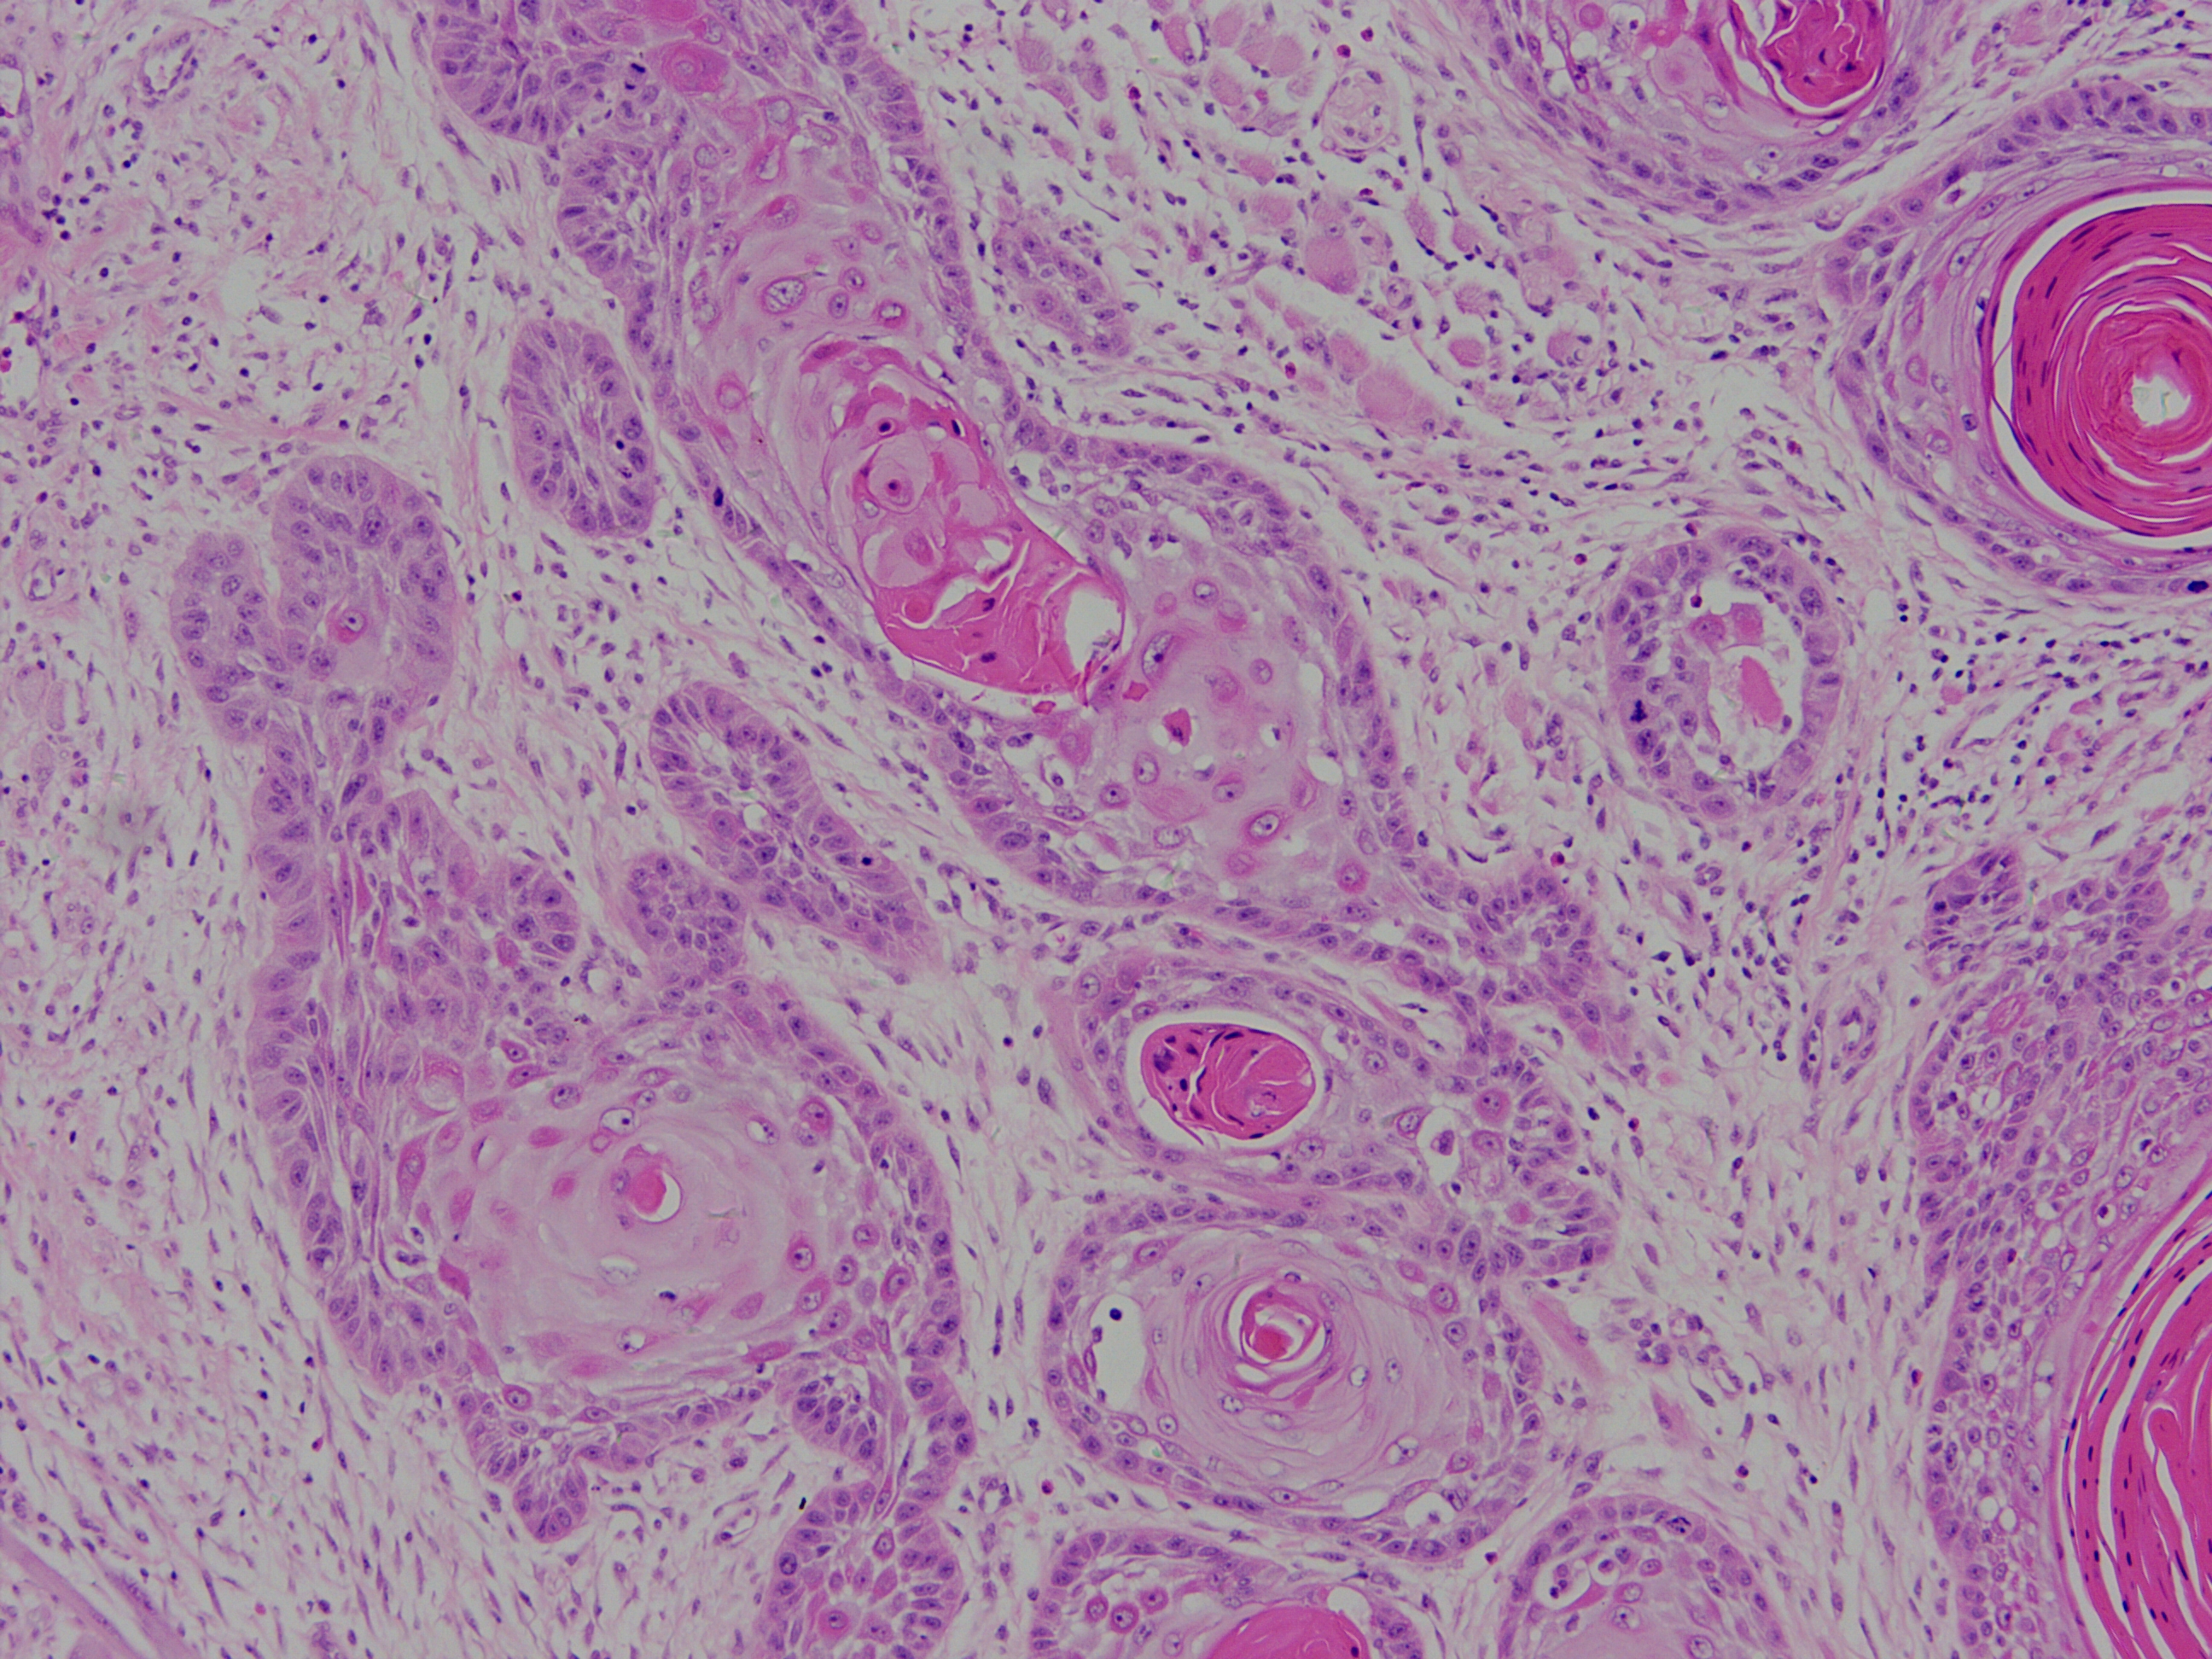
Image 1: H&E stain, 10x objective.
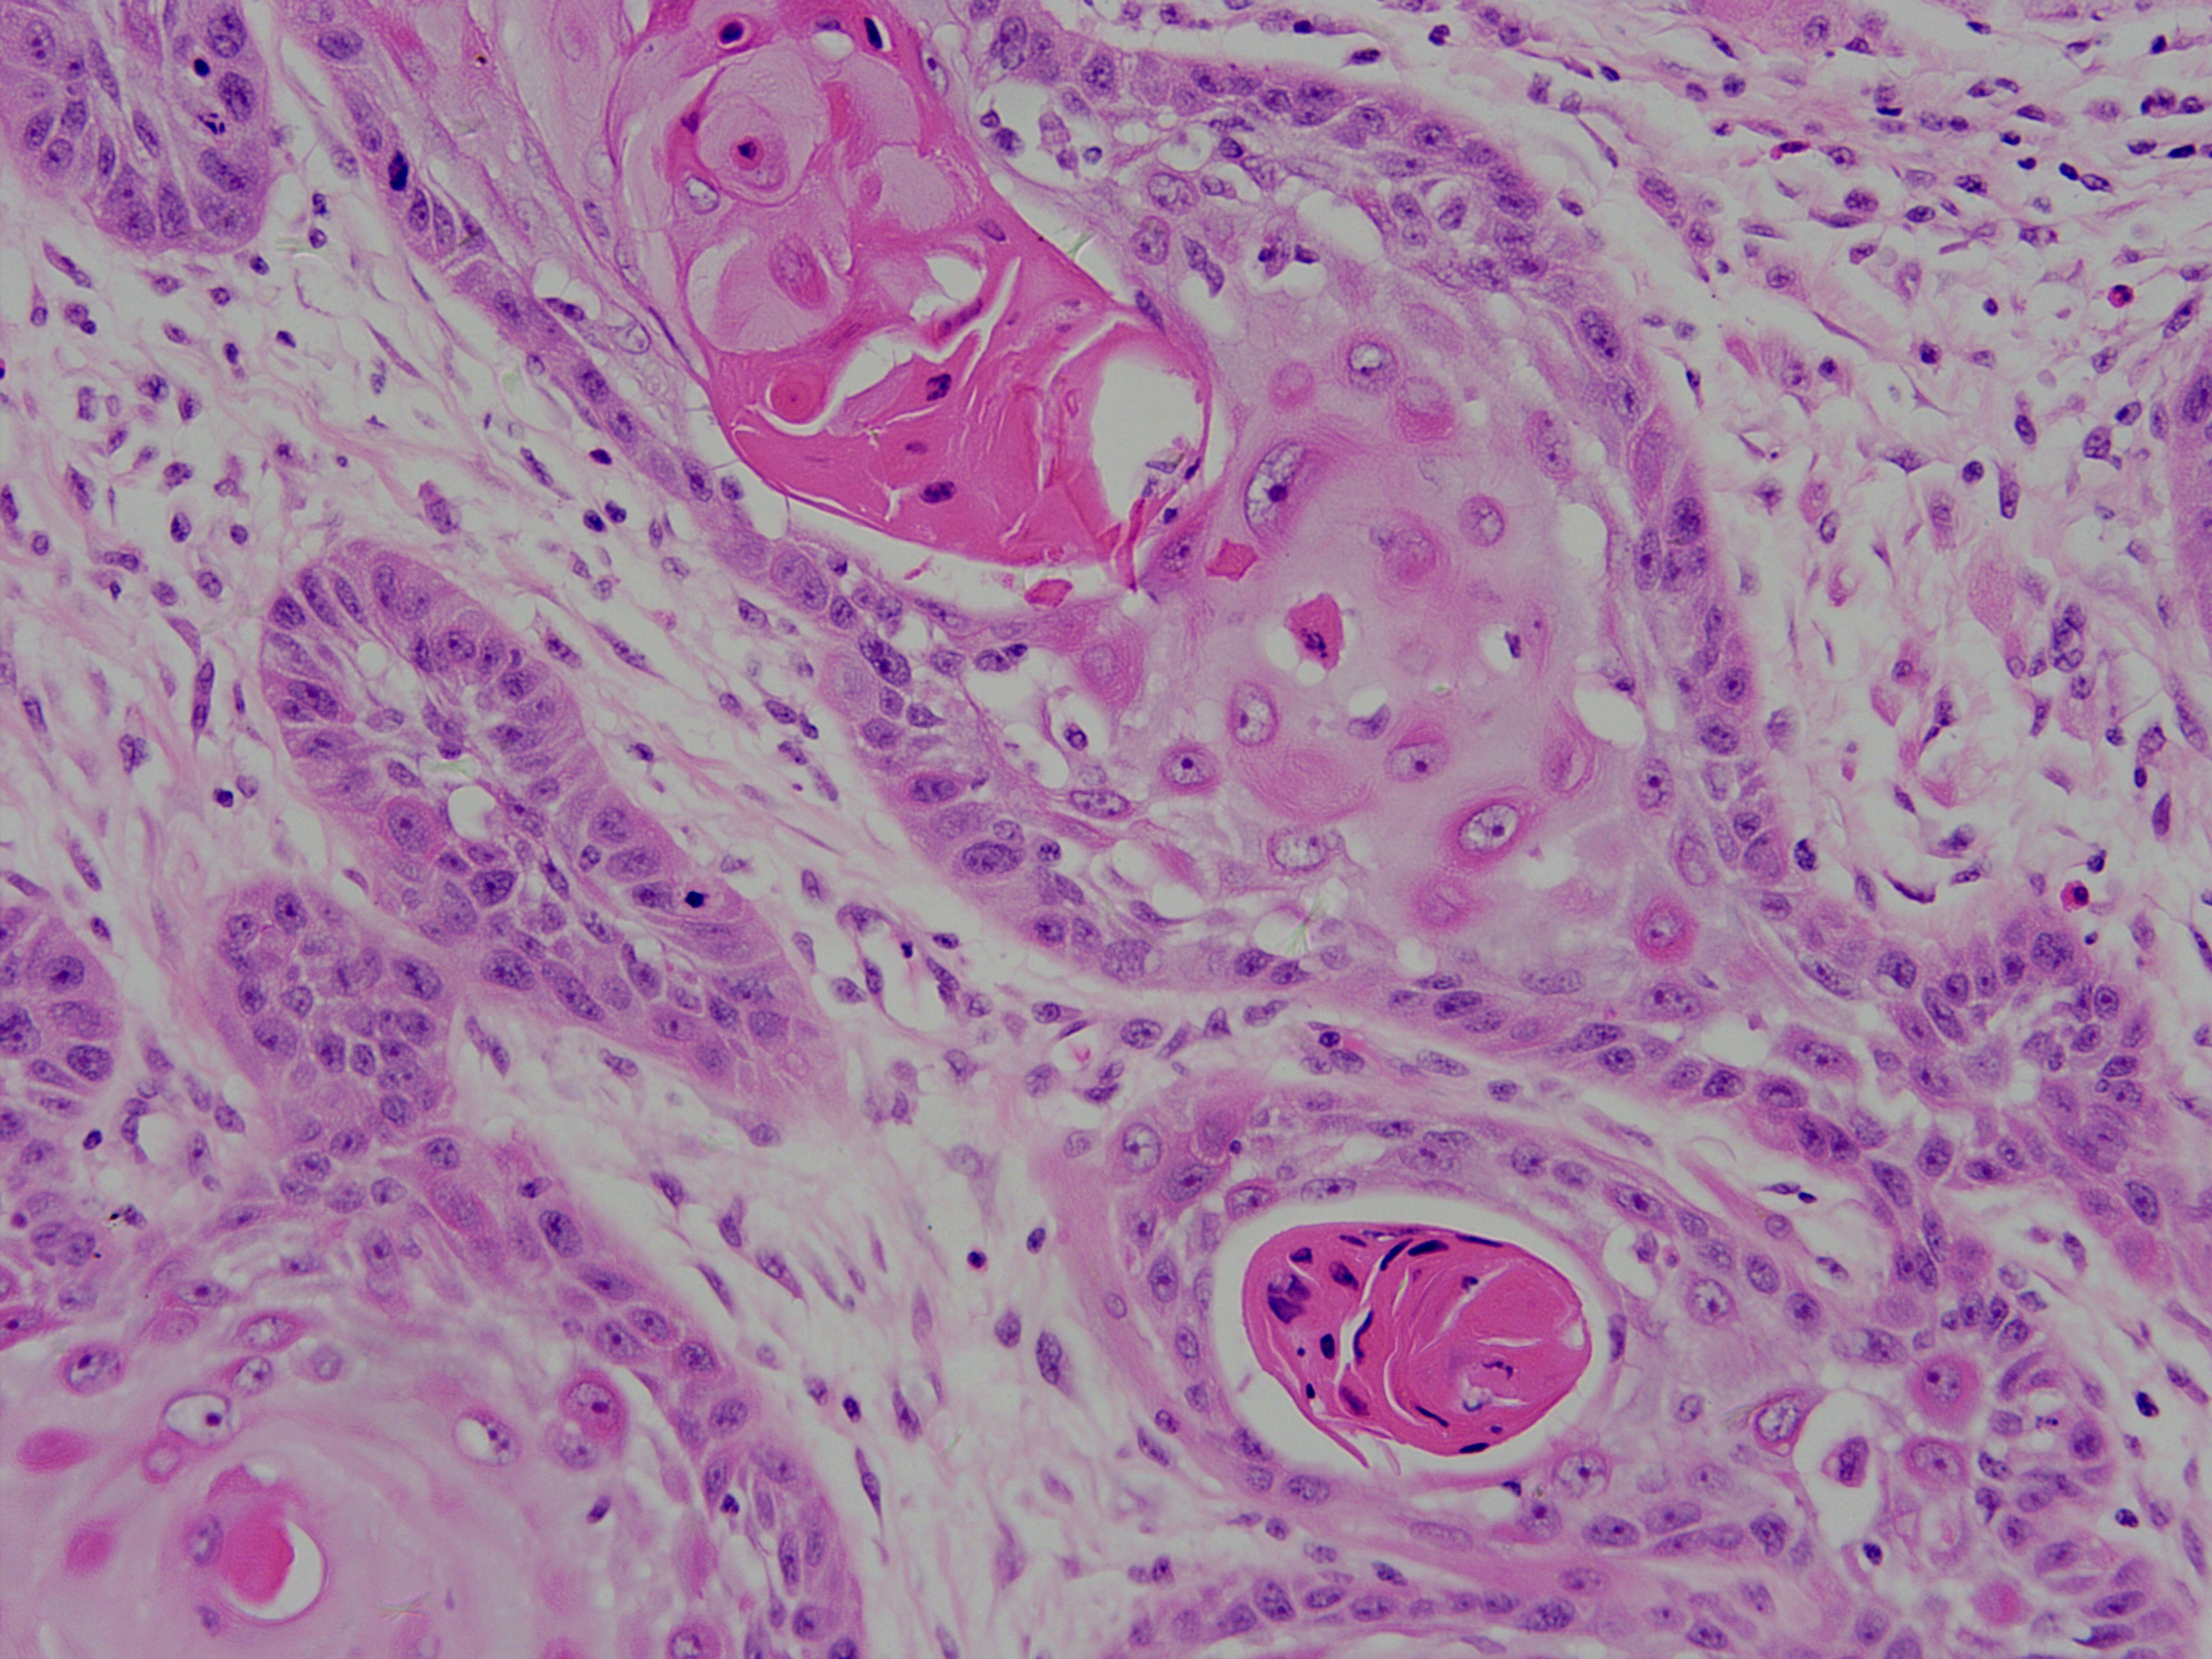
Image 2: H&E stain, 20x objective.
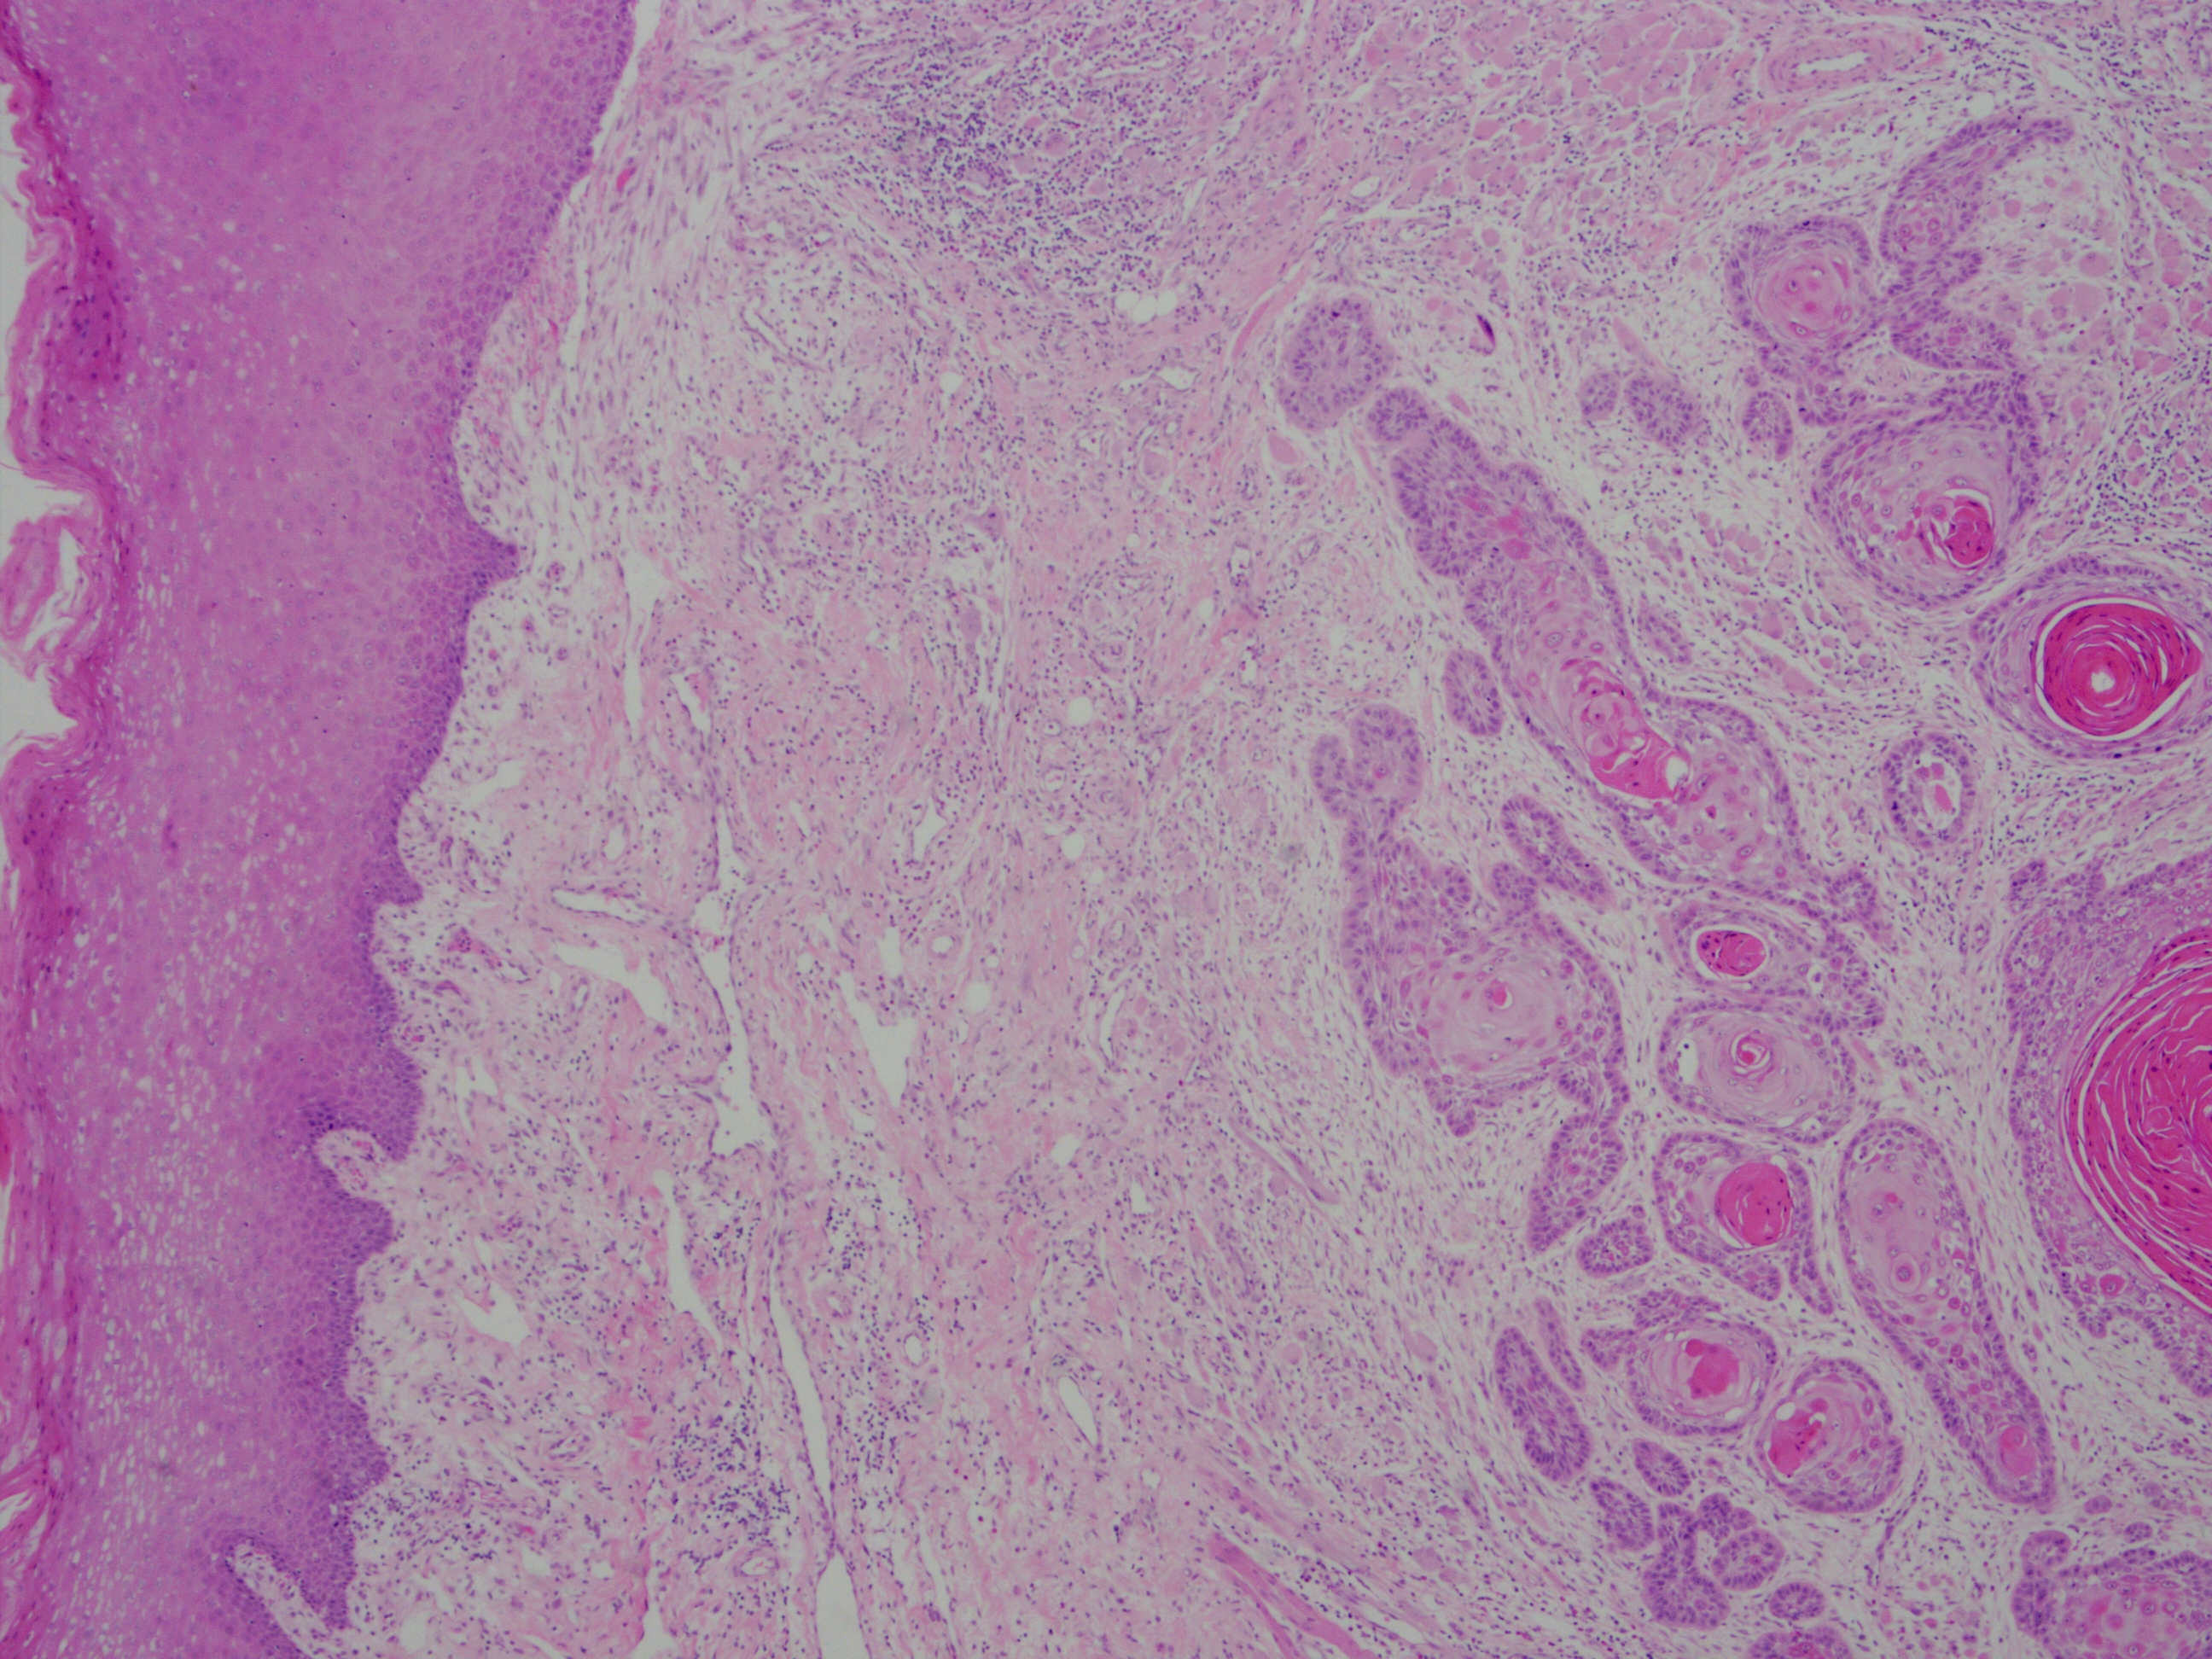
Image 3: H&E stain, 4x objective.
Paraffin section from the tongue, H&E: three microscope photos from the tumor.
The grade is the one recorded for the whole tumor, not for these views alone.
The diagnosis is squamous cell carcinoma, well differentiated.